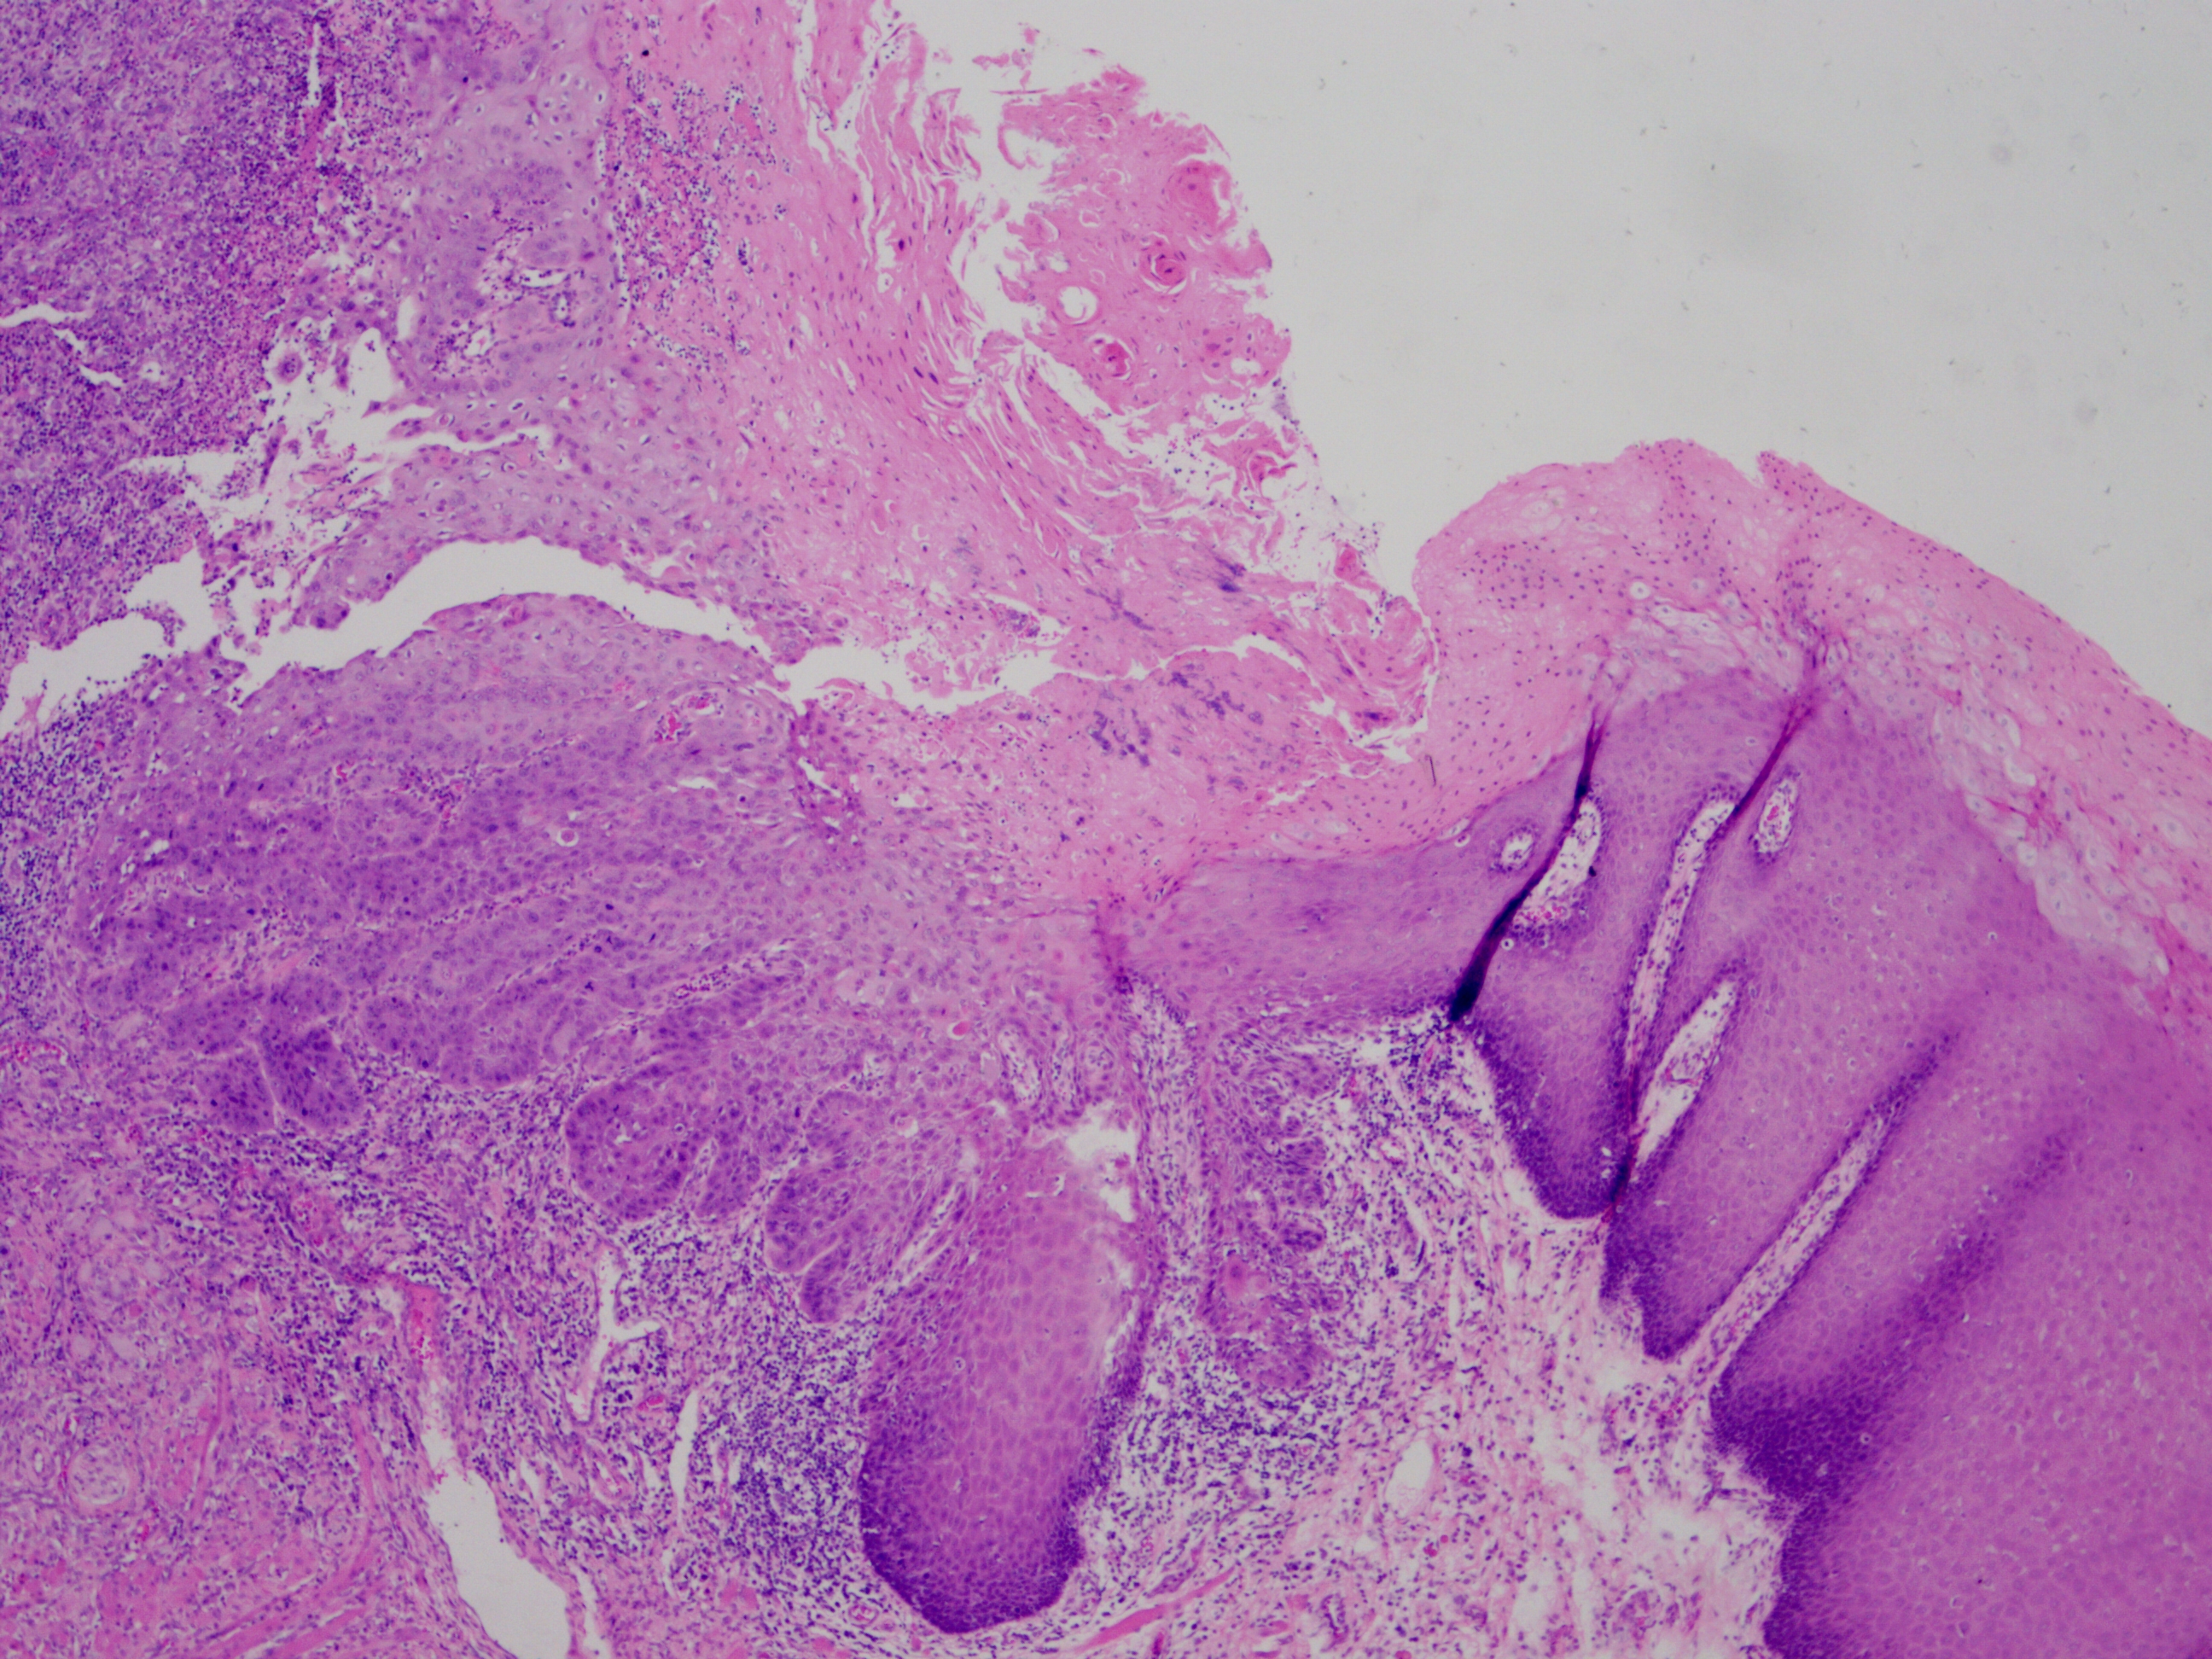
(H&E, original magnification x40)
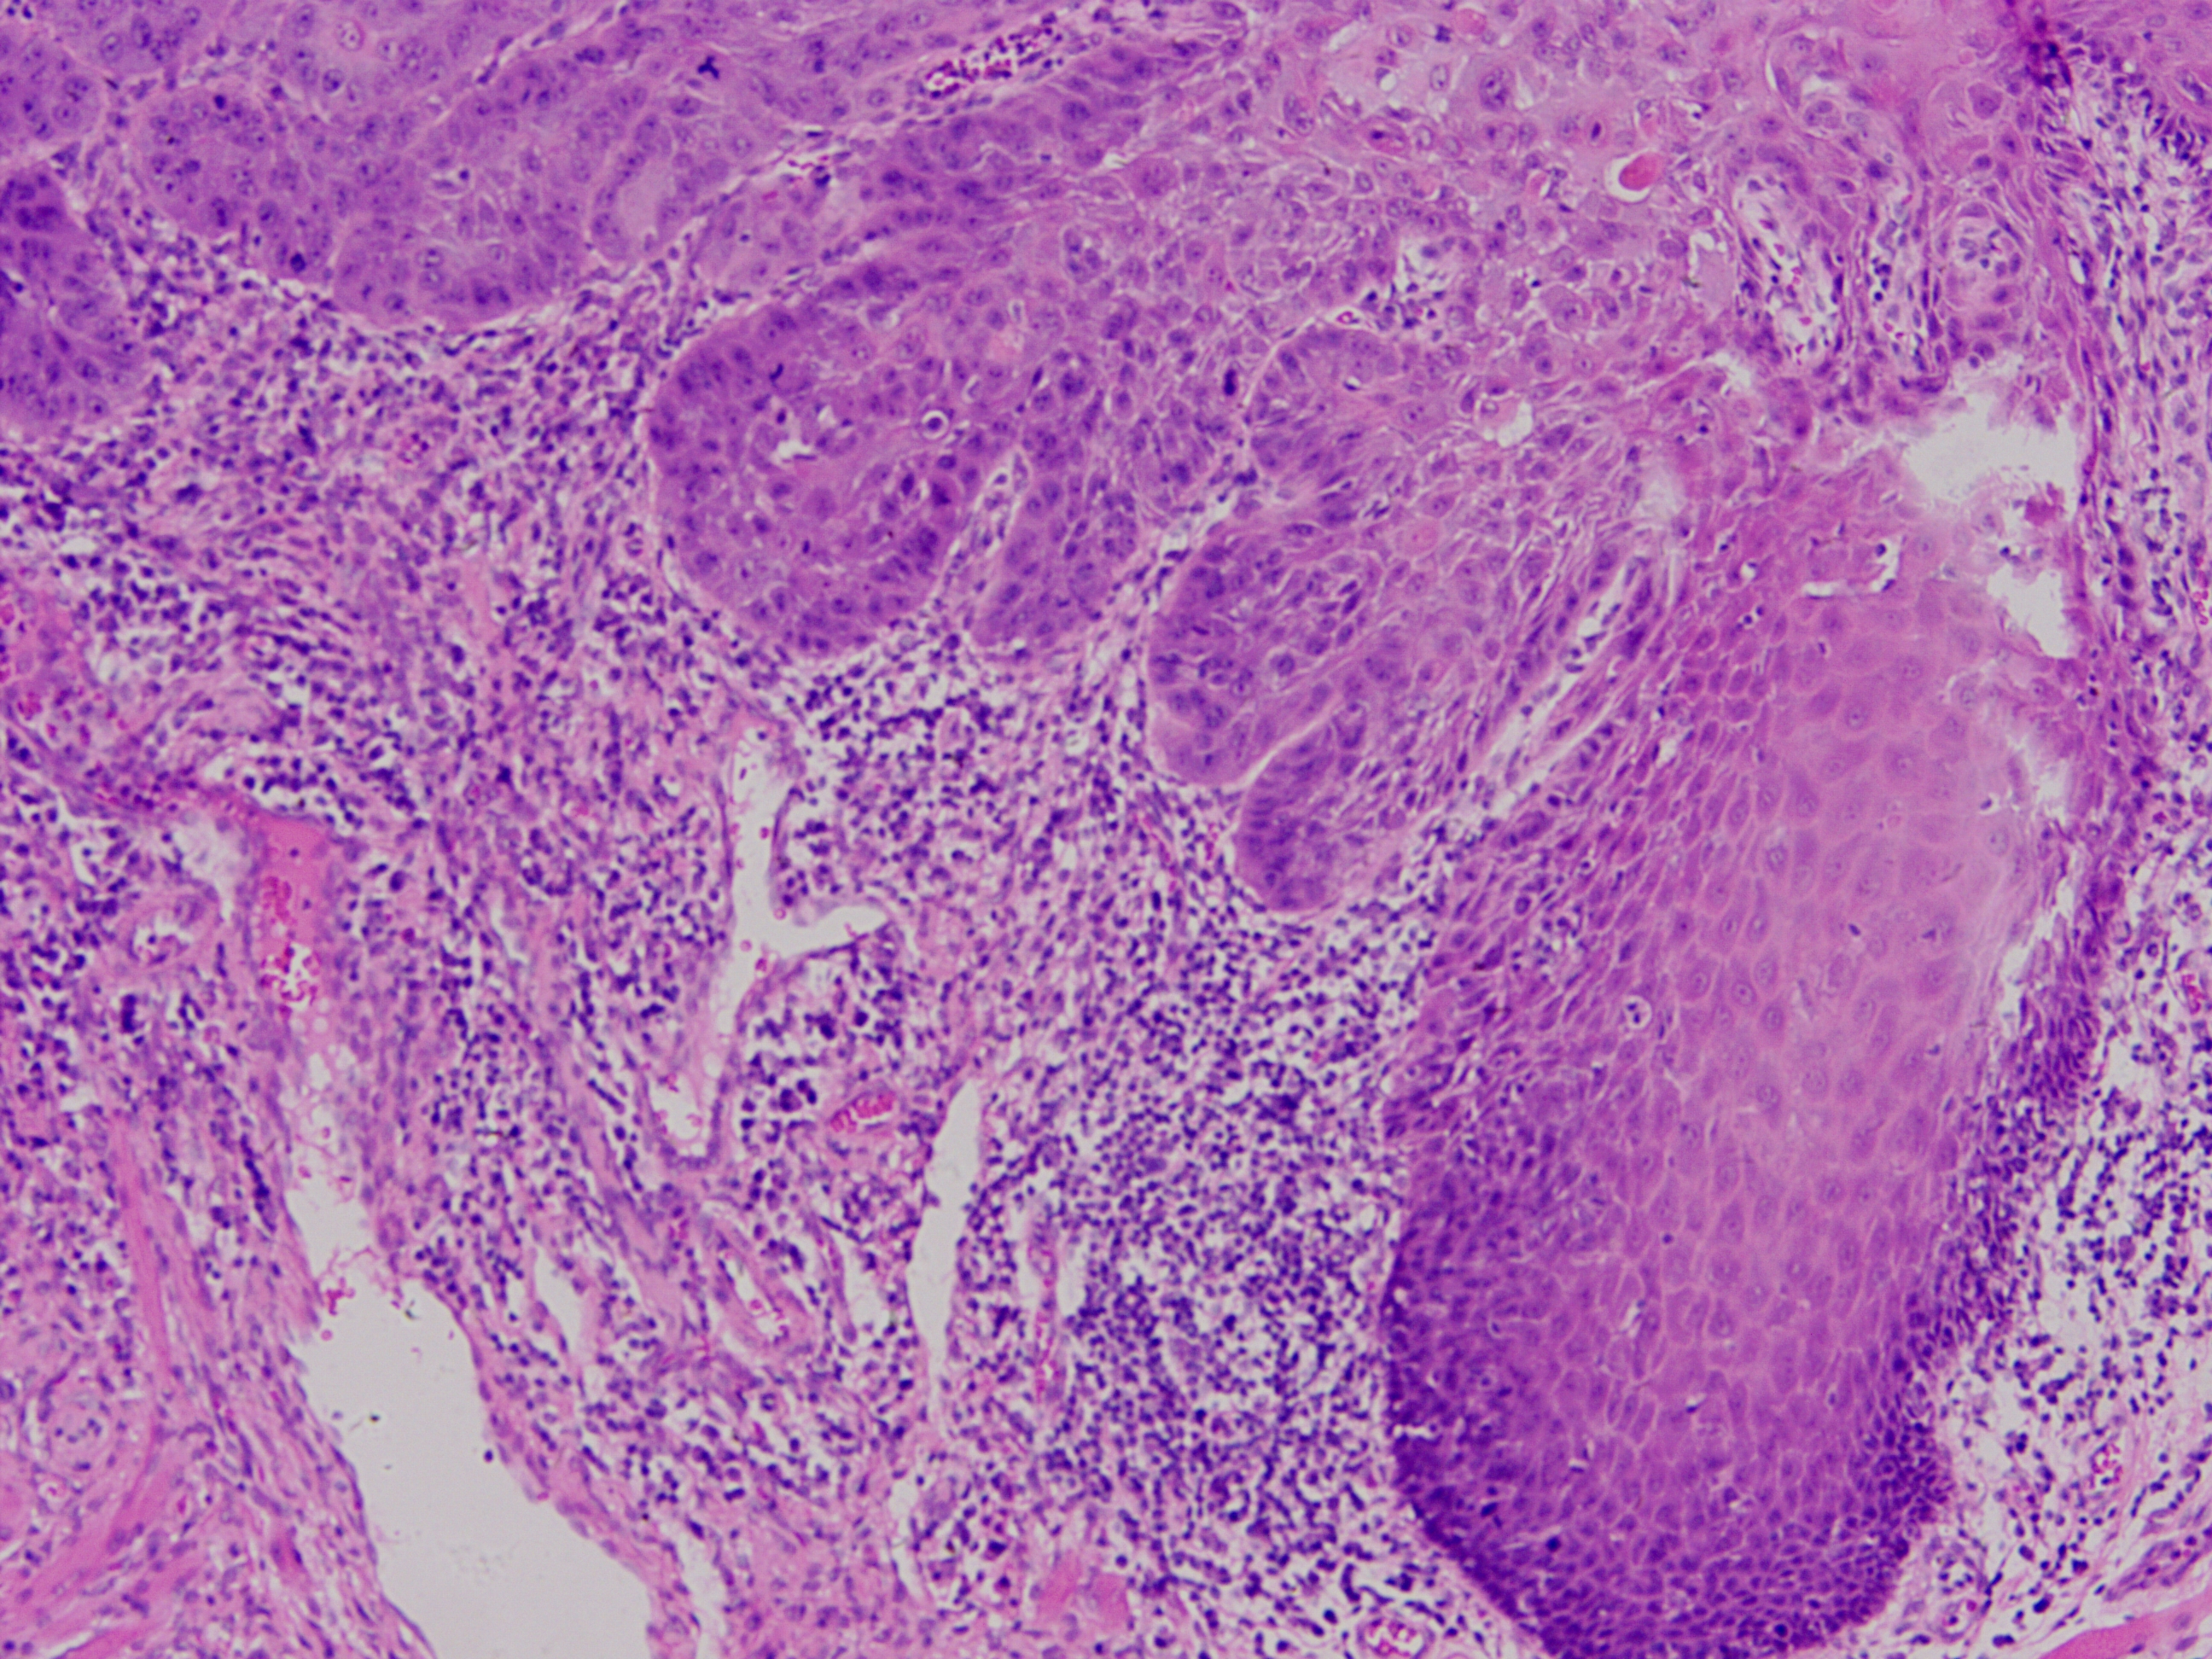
(H&E, original magnification x100)
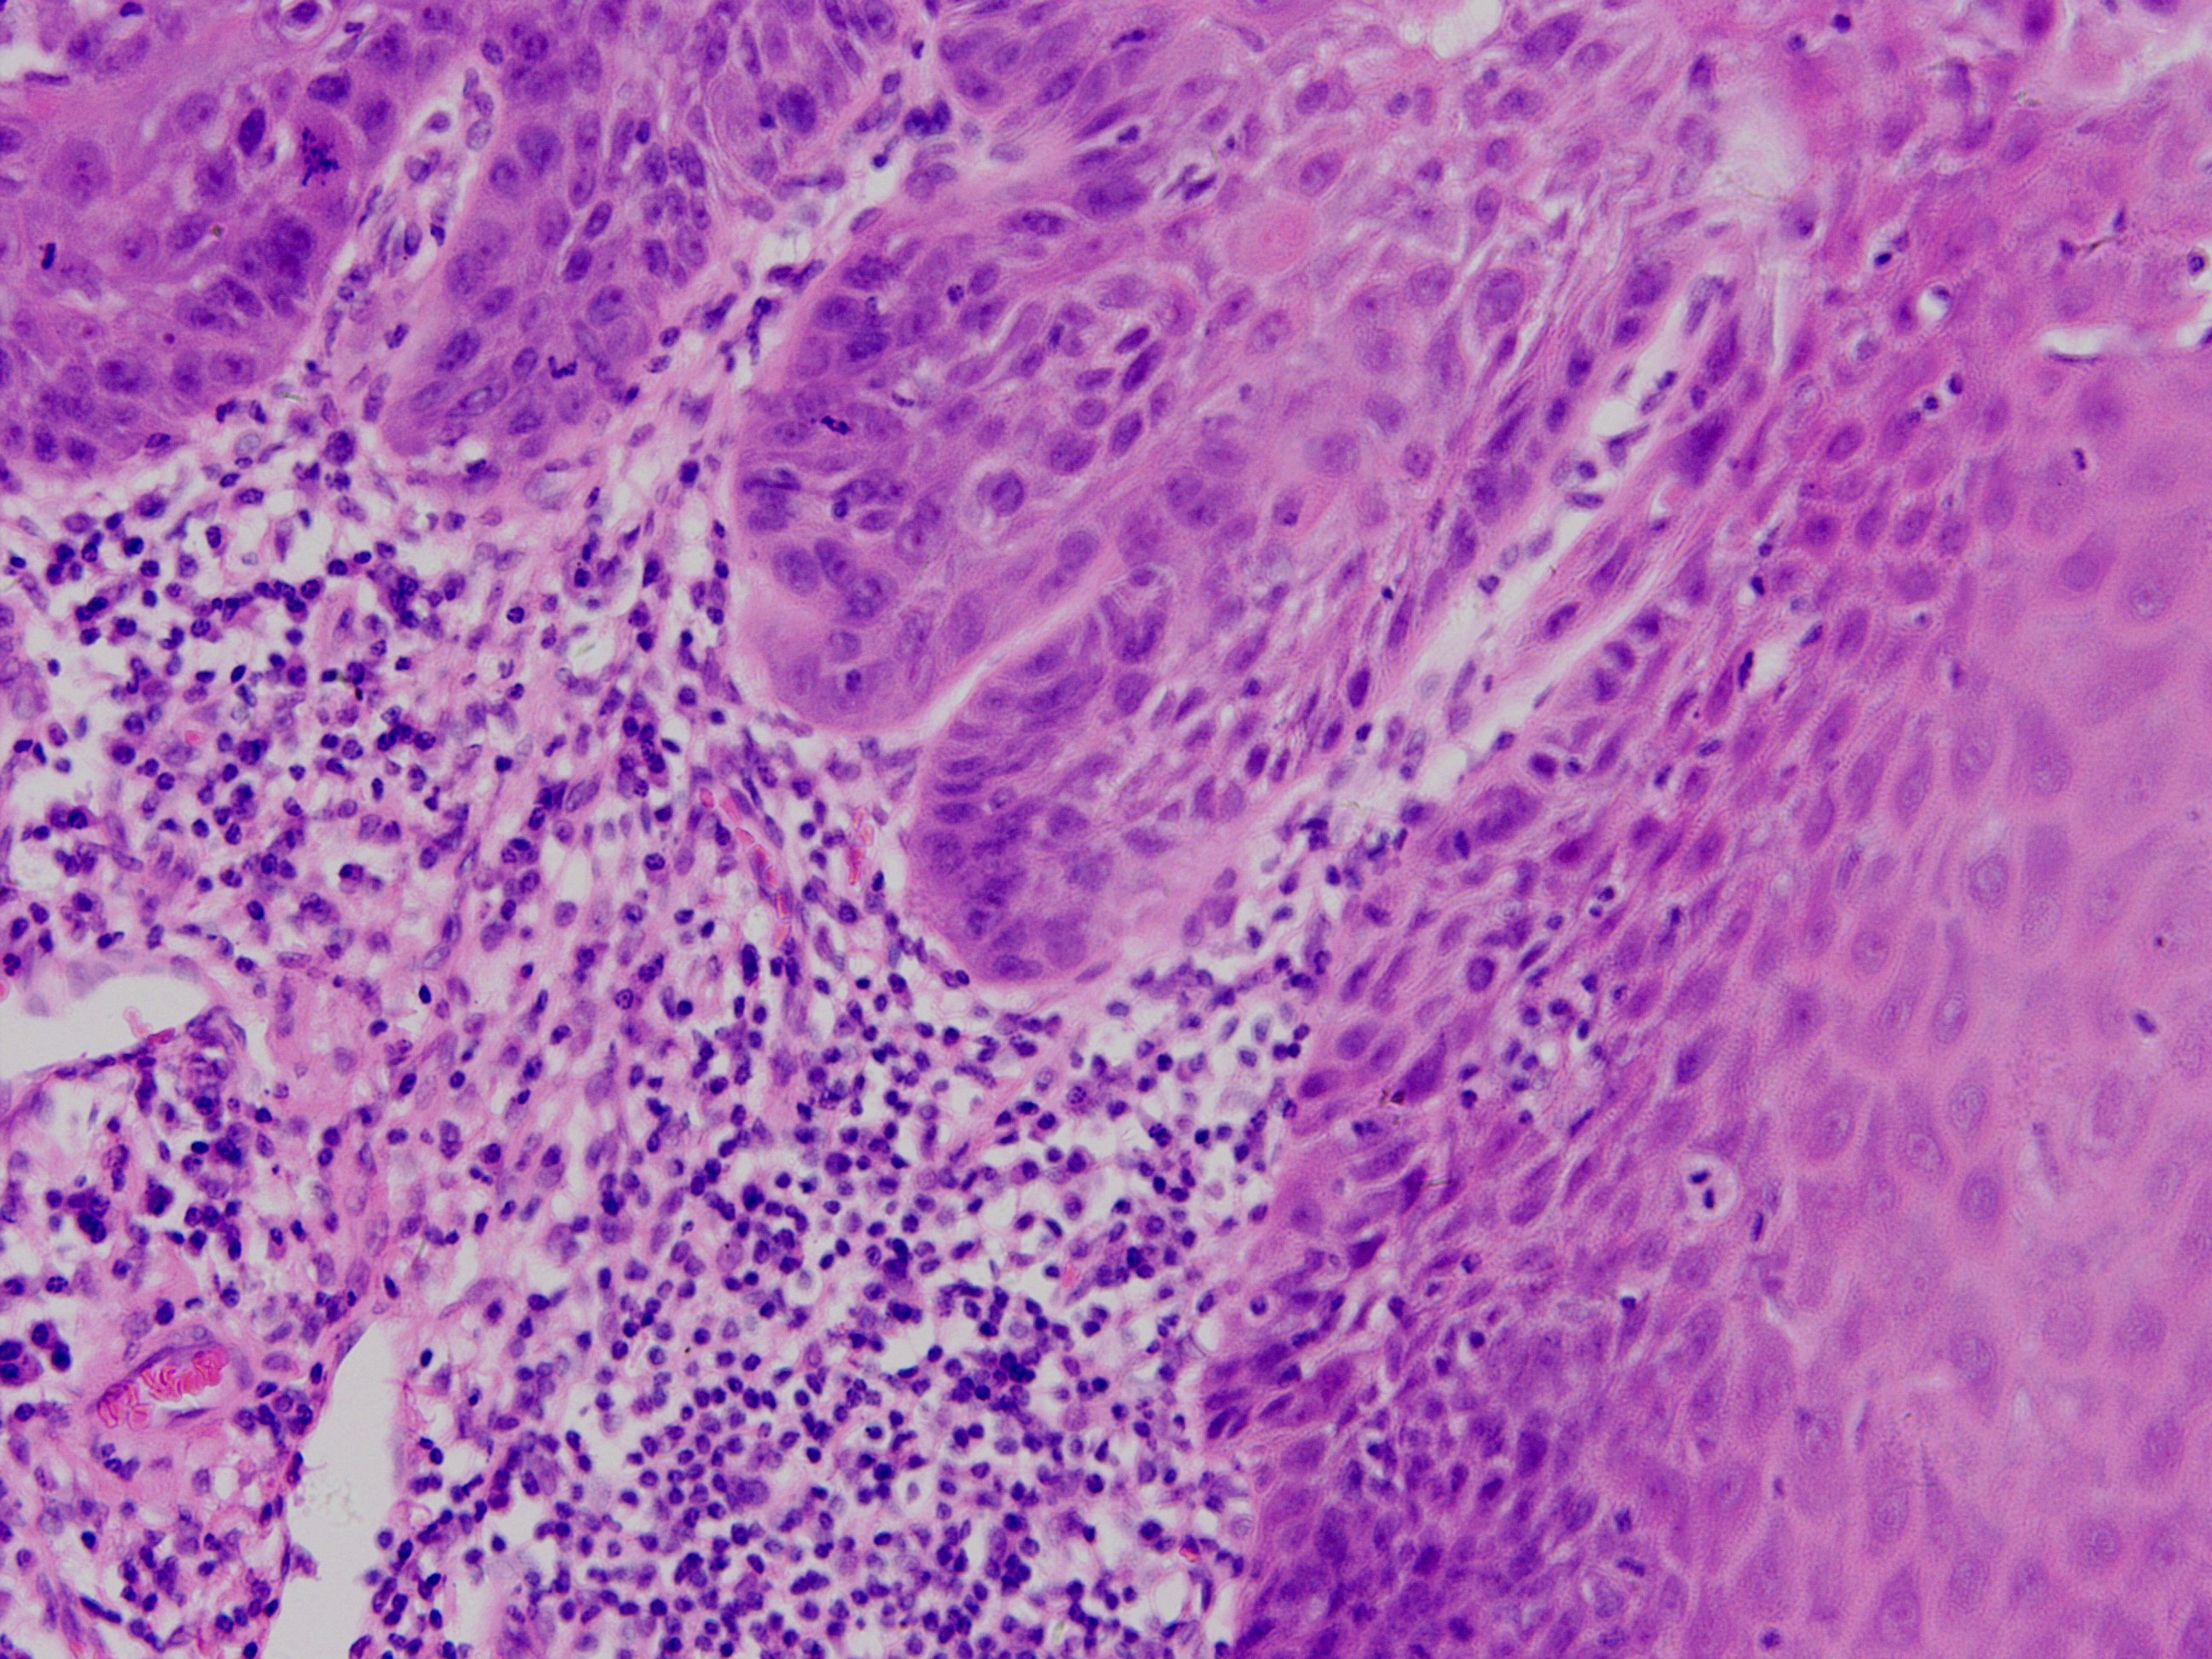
(H&E, original magnification x200)
H&E section from the tongue showing the tumor.
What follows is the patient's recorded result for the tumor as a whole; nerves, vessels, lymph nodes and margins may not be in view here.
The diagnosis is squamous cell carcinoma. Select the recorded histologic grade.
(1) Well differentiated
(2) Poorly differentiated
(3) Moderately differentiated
Answer: (3) Moderately differentiated.
There is no record of vascular invasion, perineural invasion or lymph node metastasis. The resection margin was negative.